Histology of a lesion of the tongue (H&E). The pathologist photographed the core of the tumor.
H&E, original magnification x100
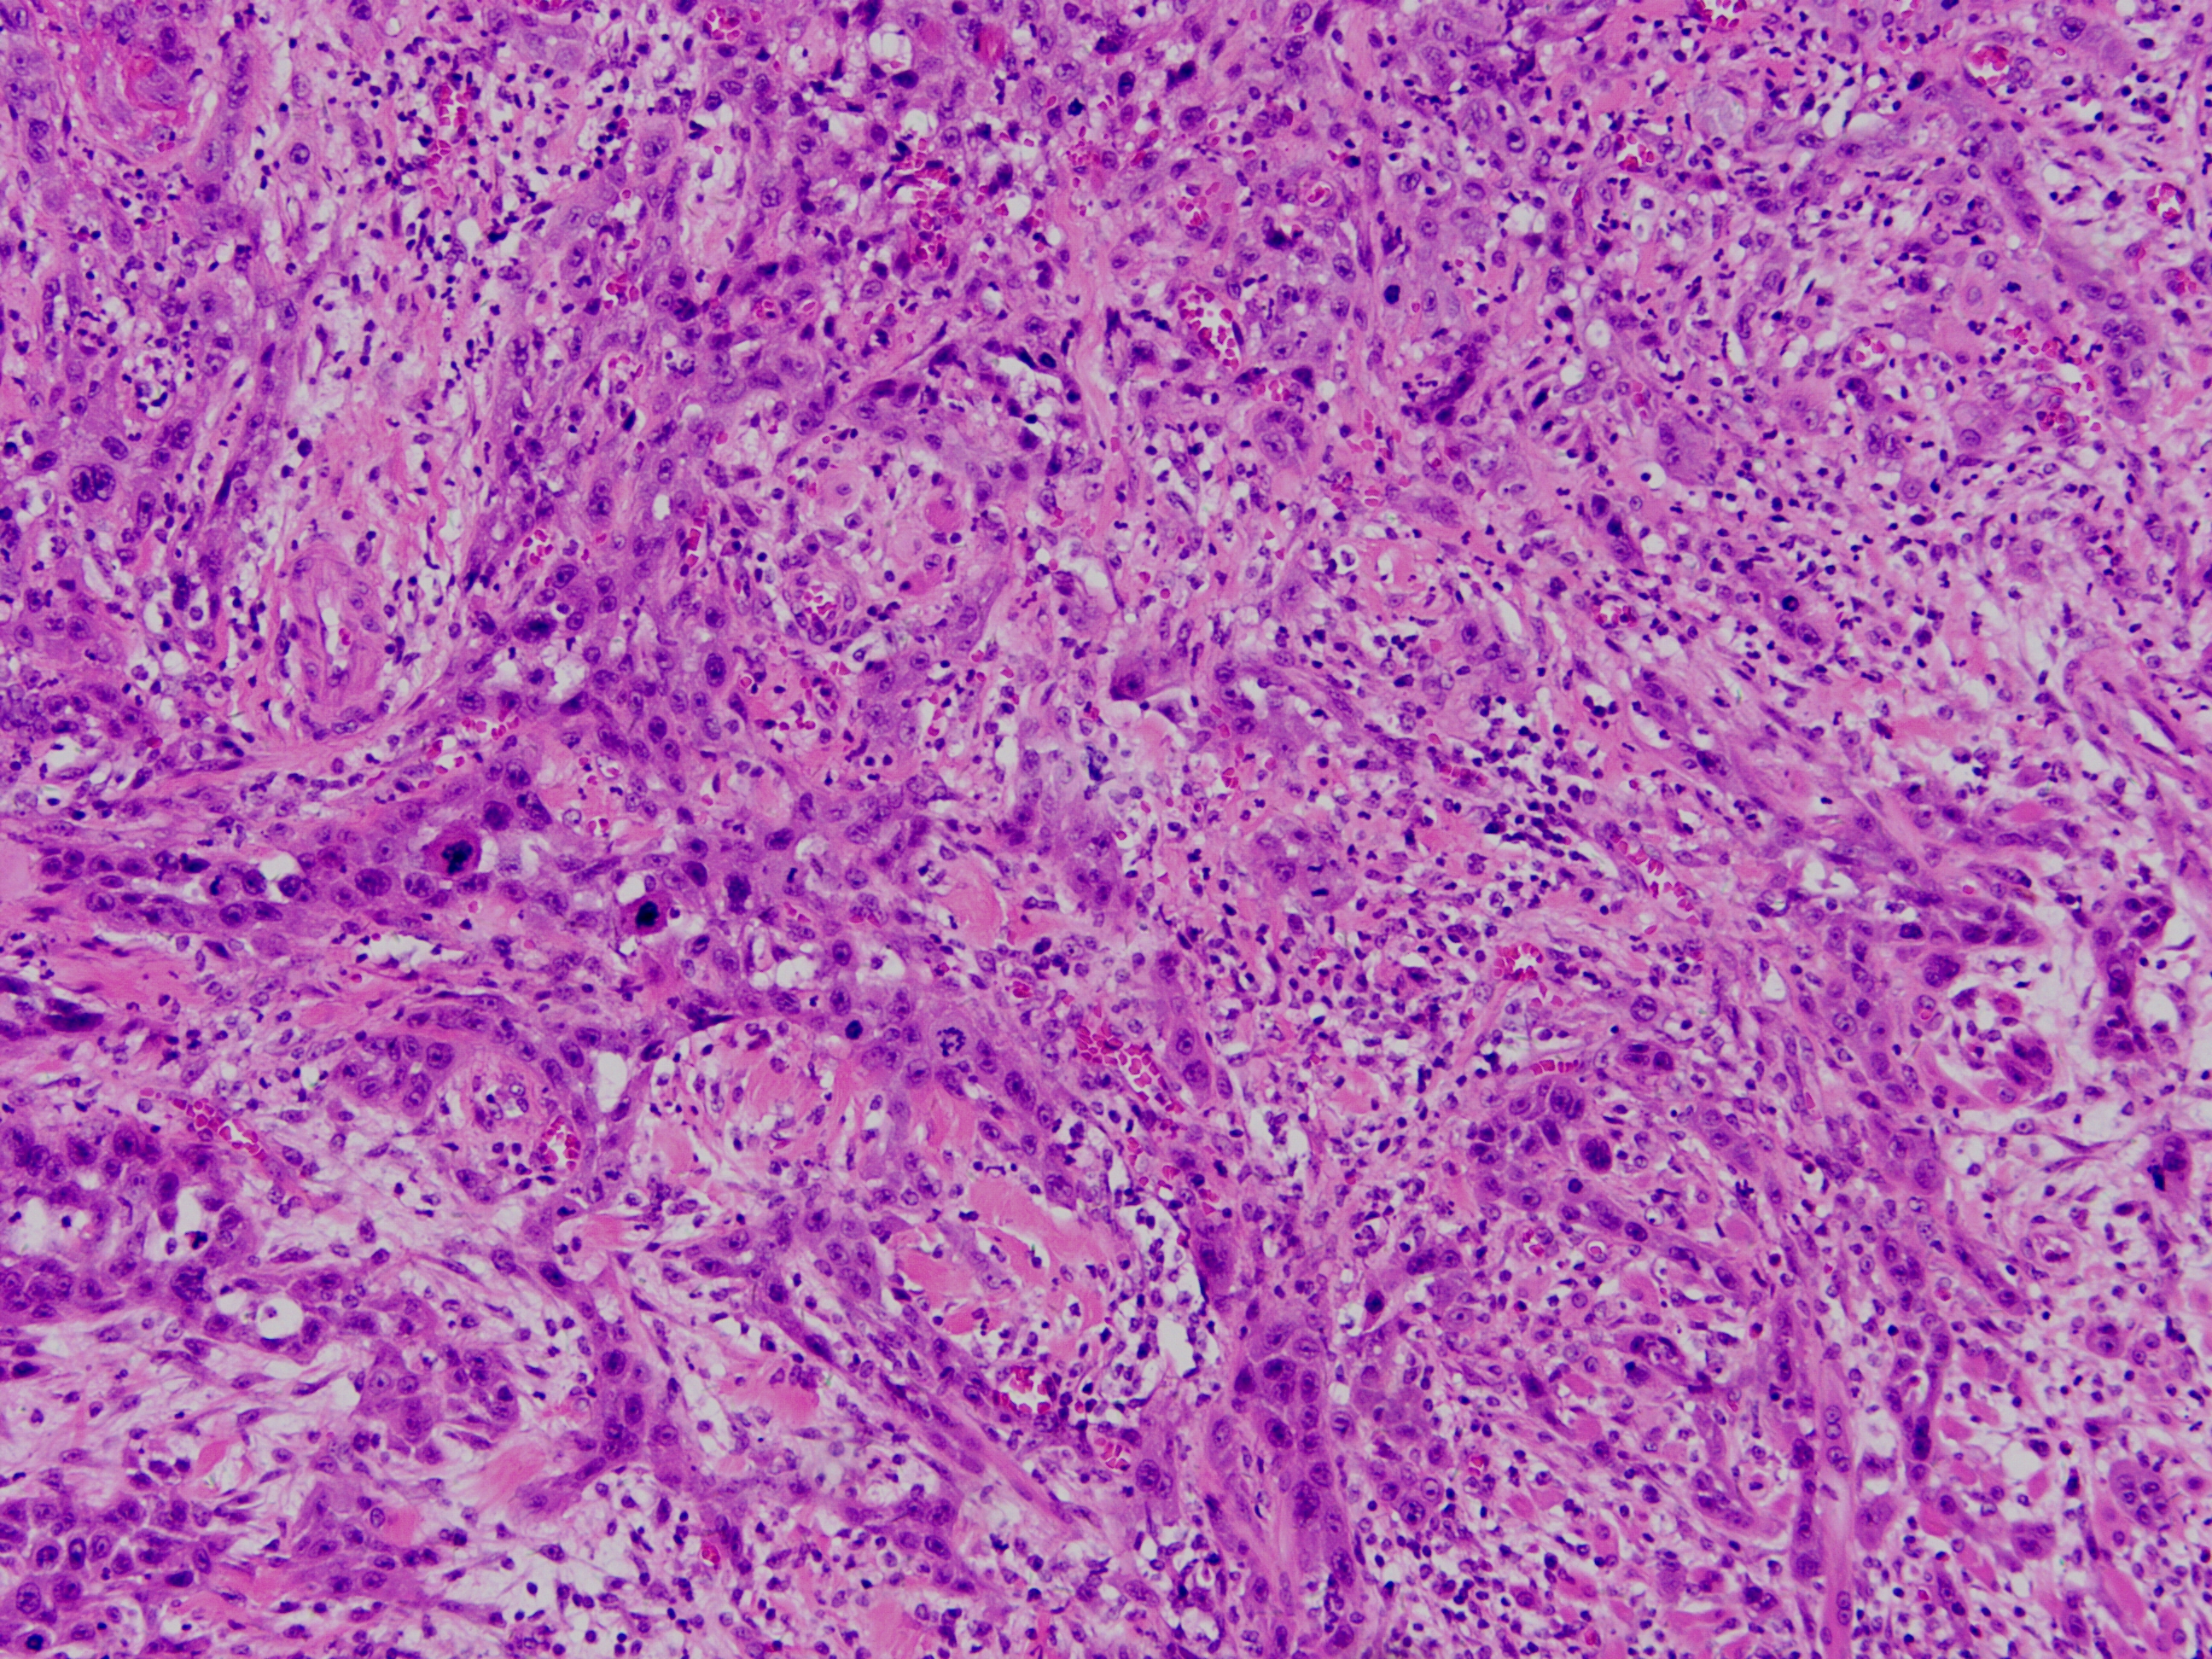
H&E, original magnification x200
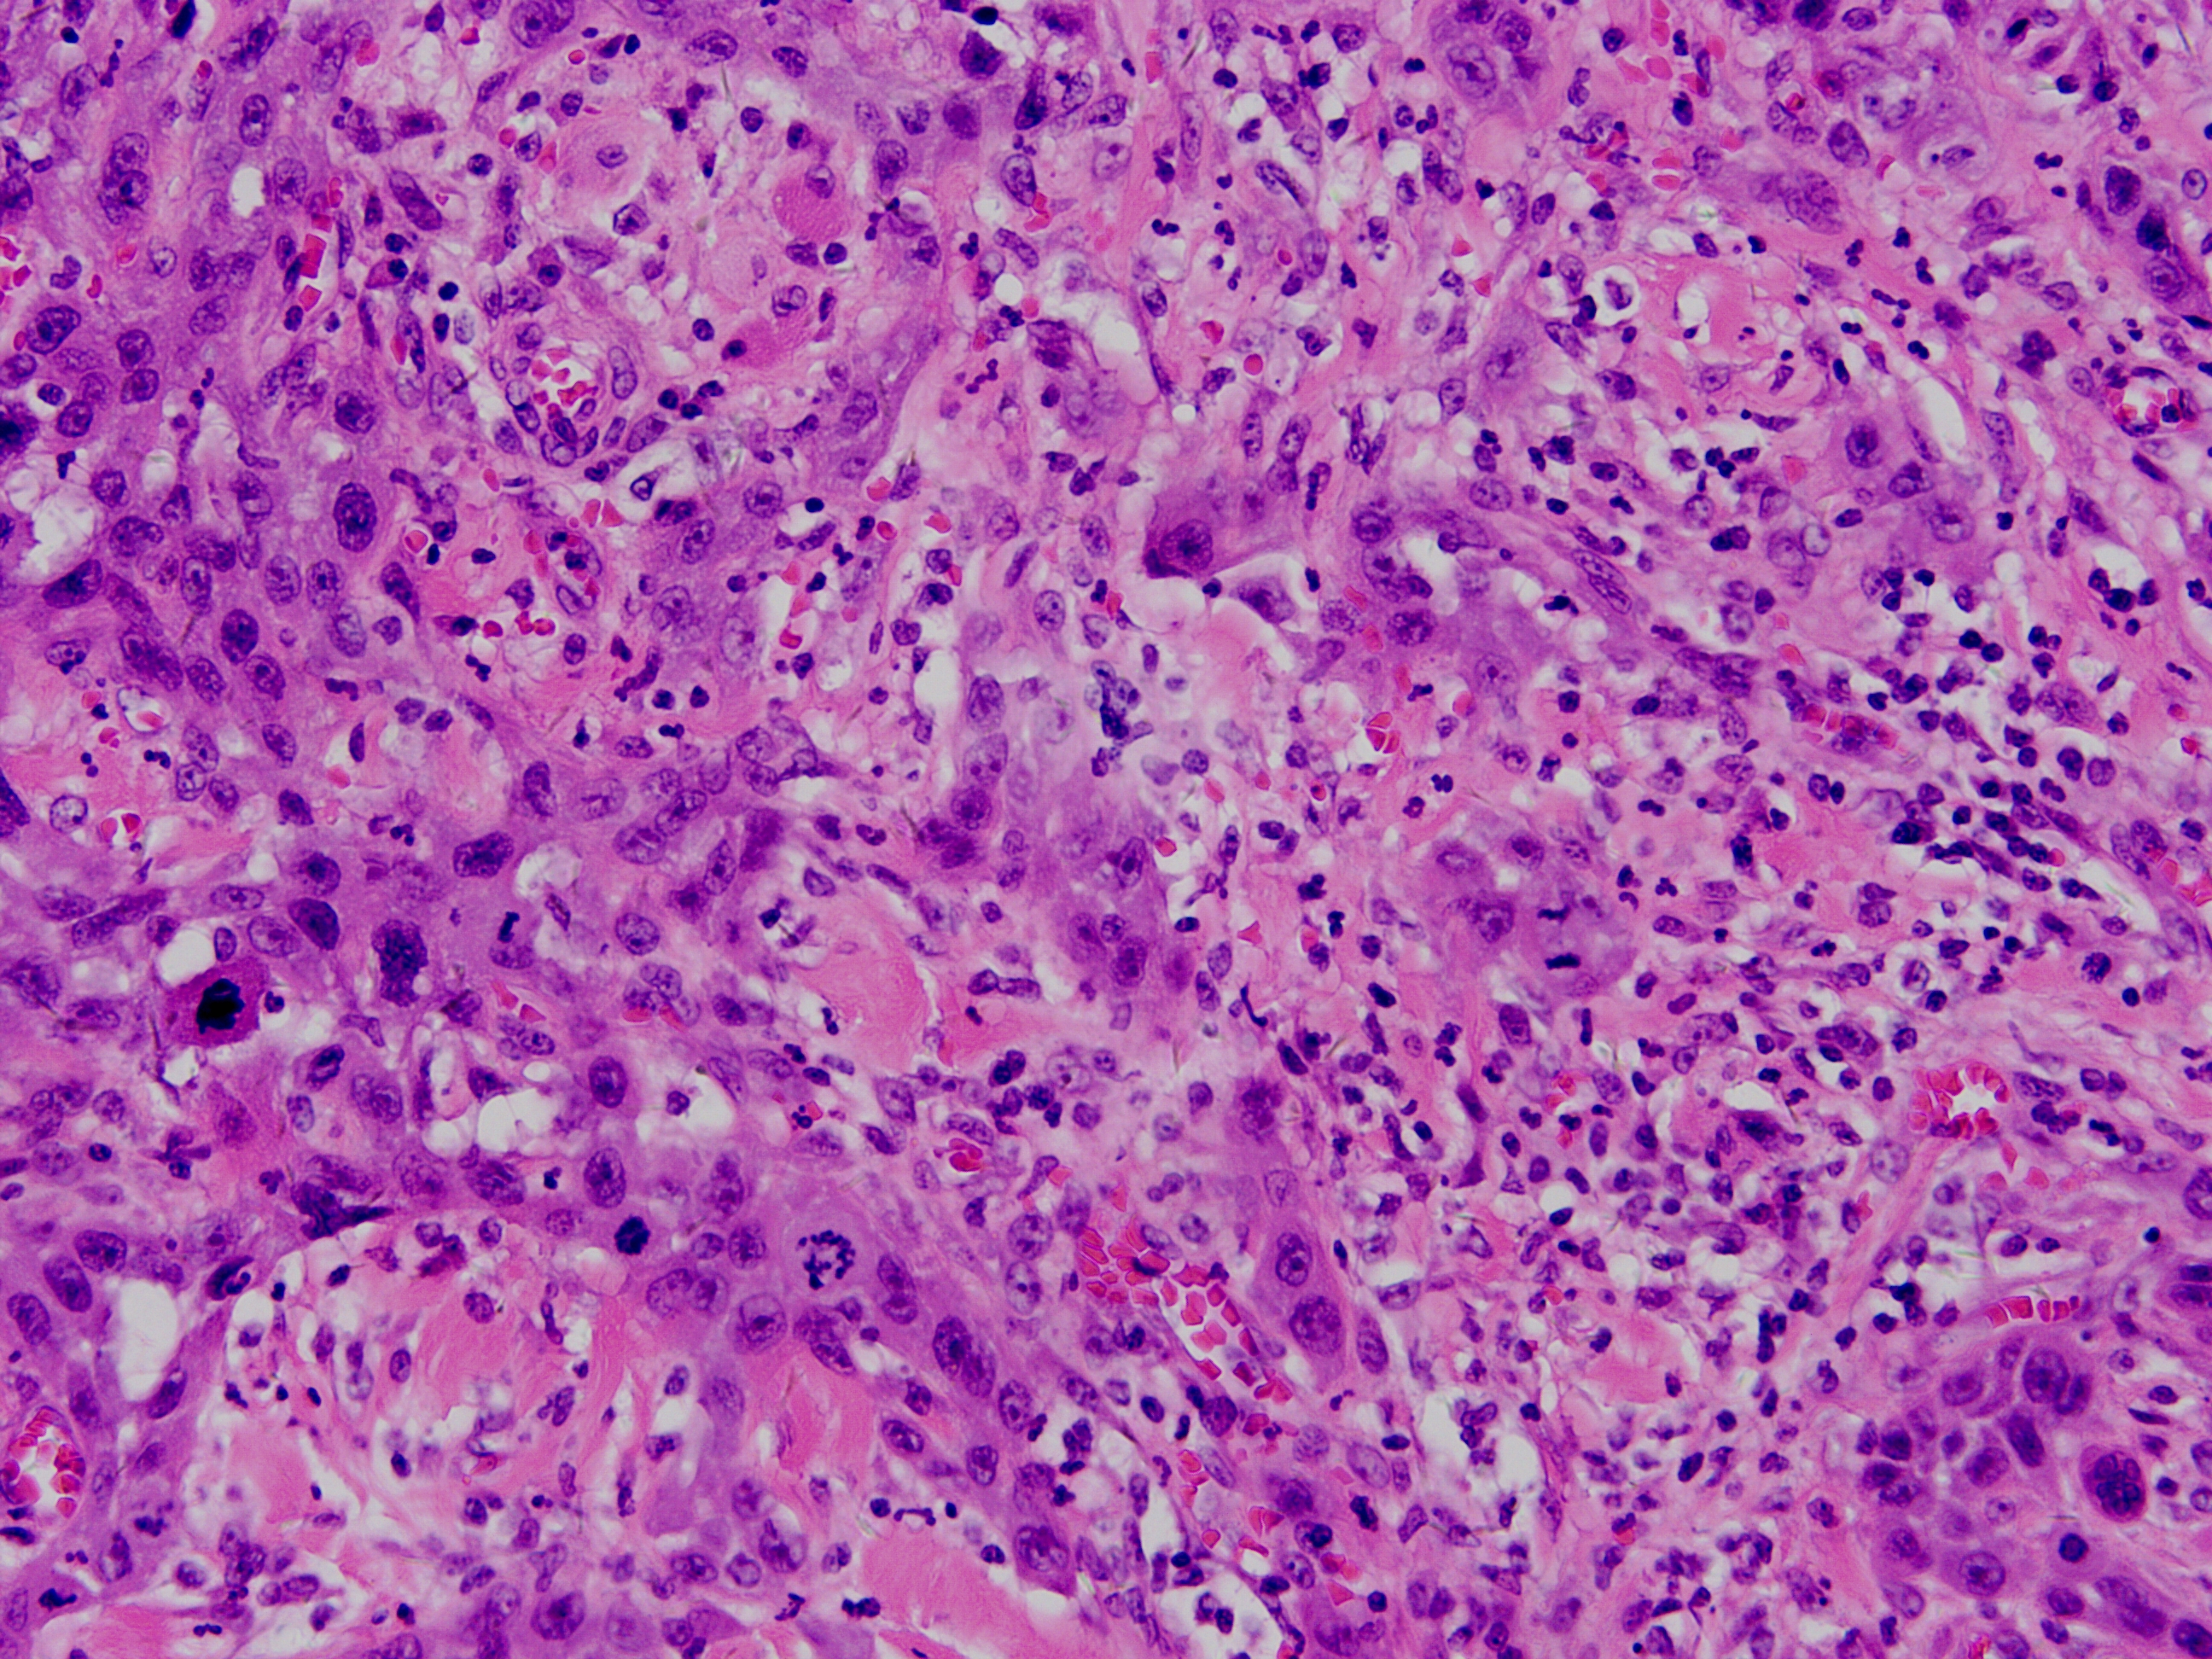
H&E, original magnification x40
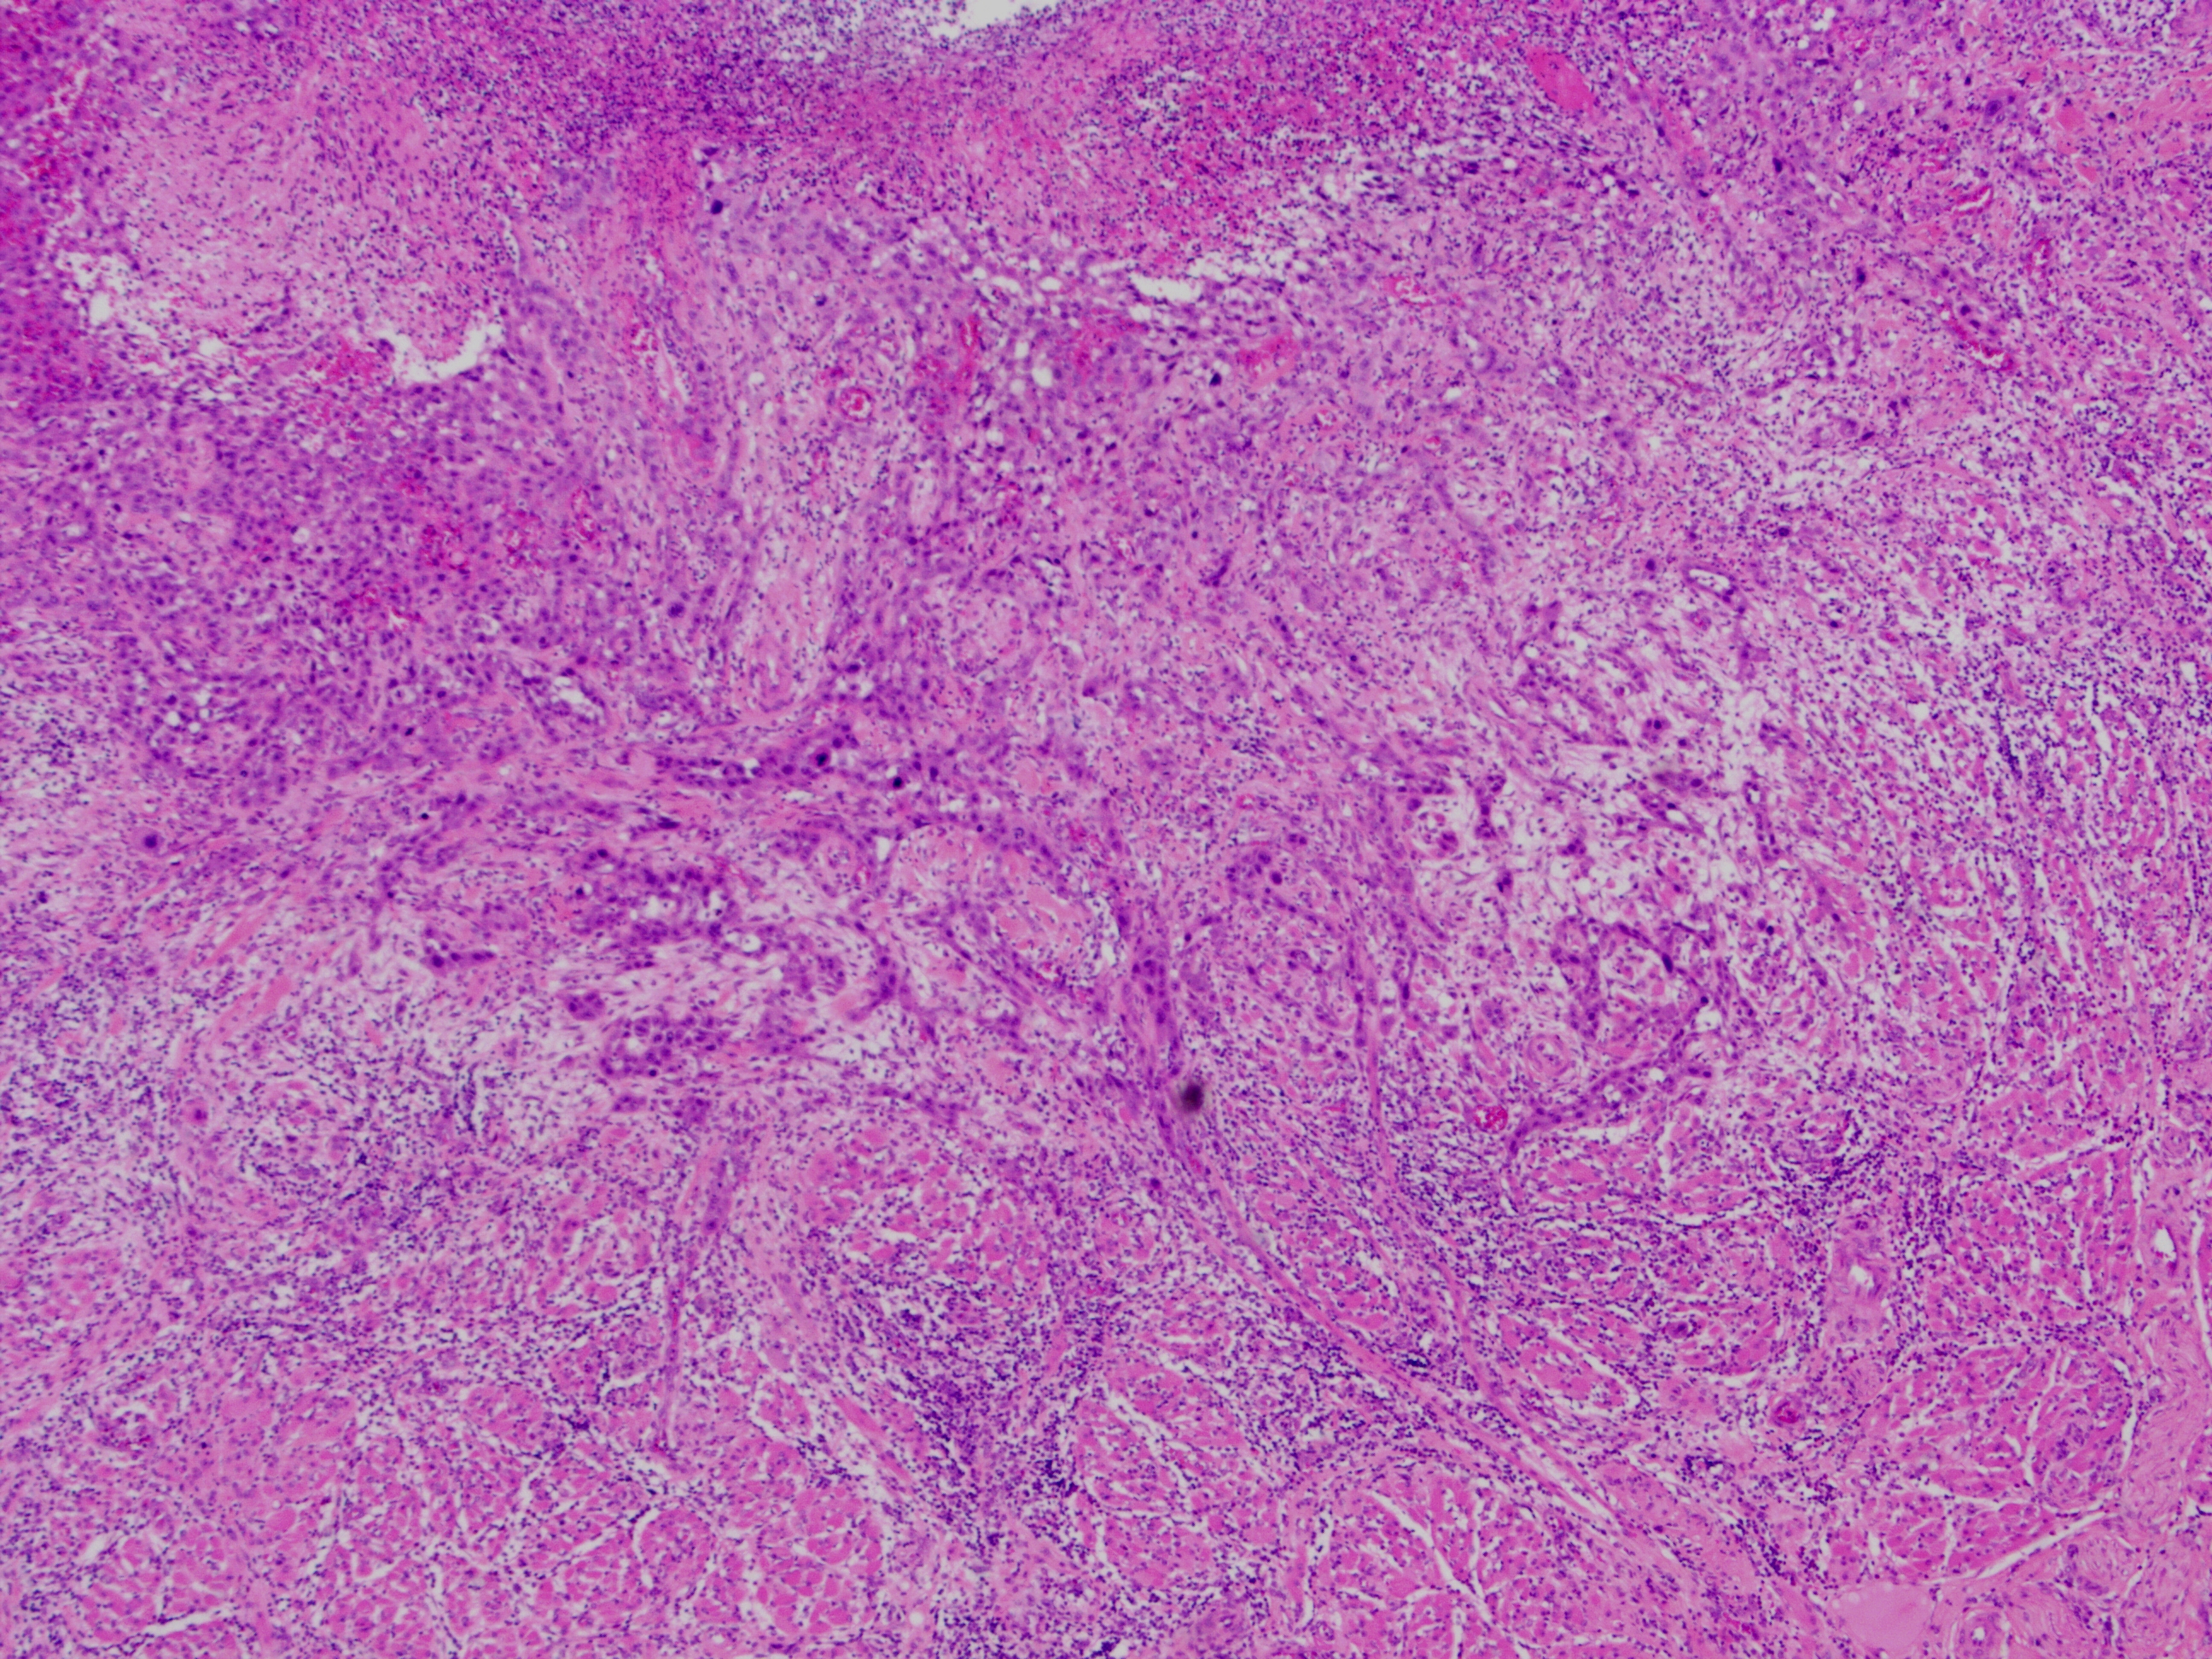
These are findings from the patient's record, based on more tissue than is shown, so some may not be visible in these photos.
The diagnosis is squamous cell carcinoma, poorly differentiated. There is no record of perineural invasion (PNI), intravascular tumor emboli or lymph node metastasis. The resection margin was recorded as negative.